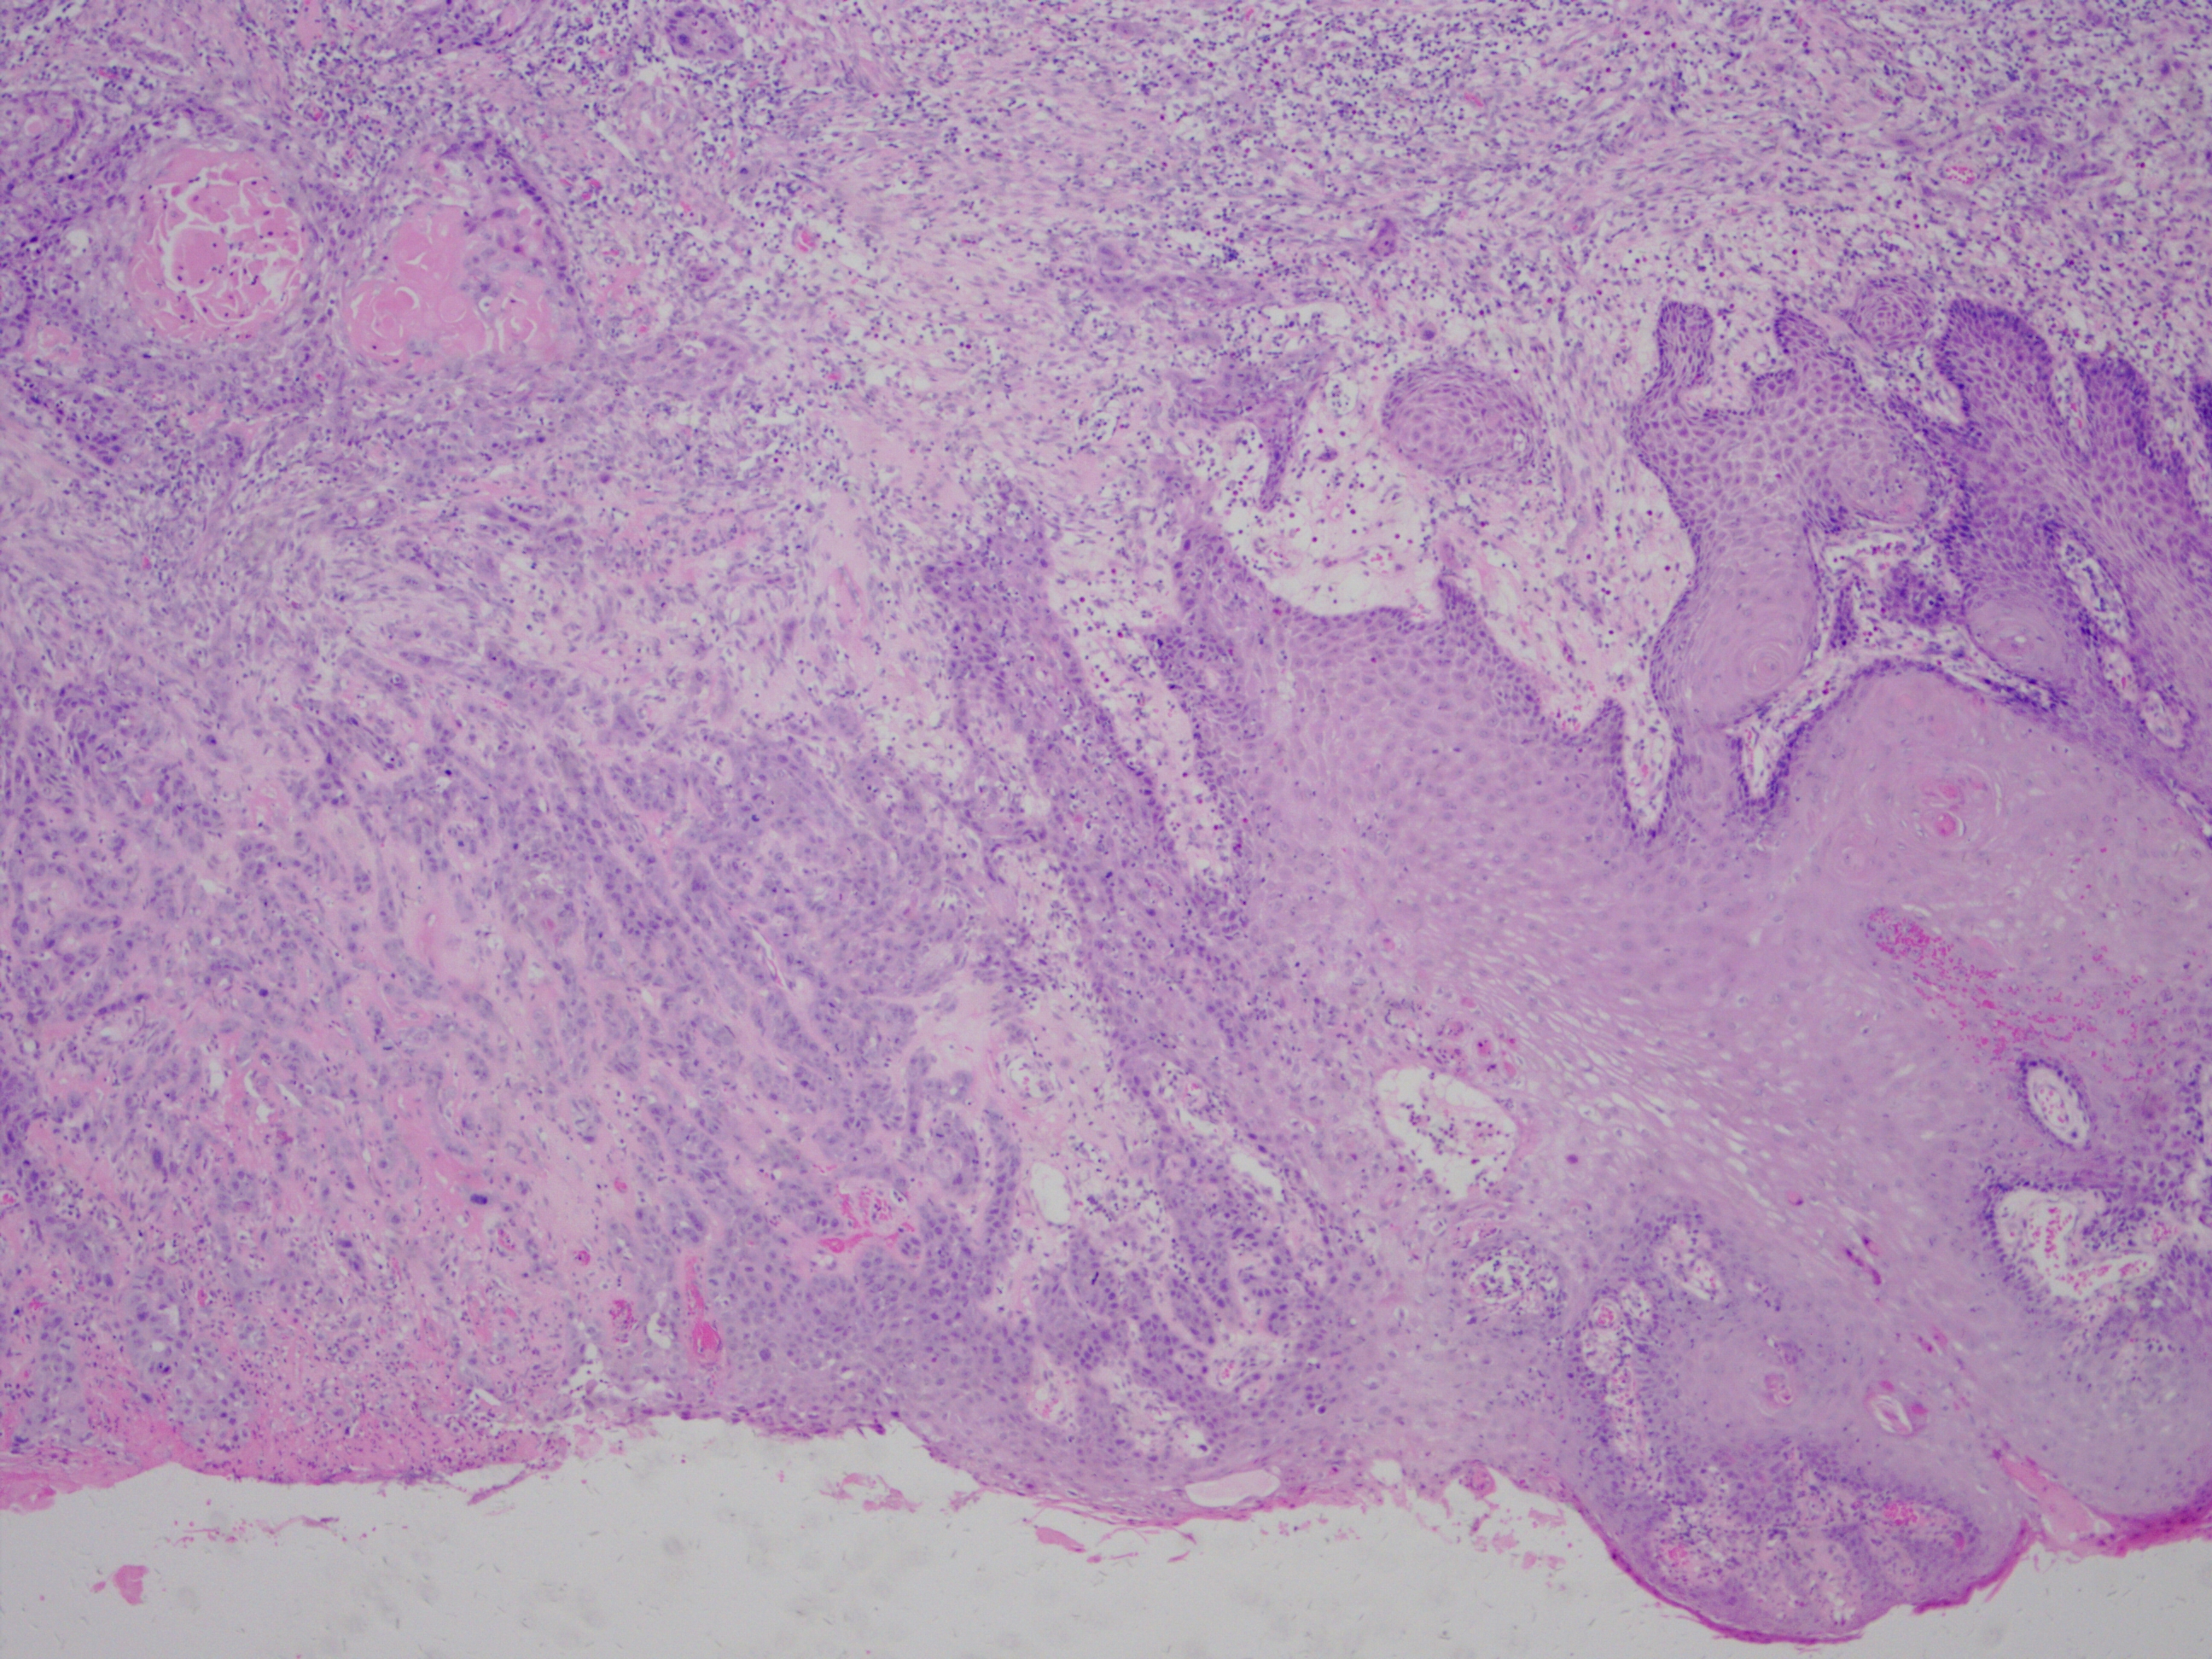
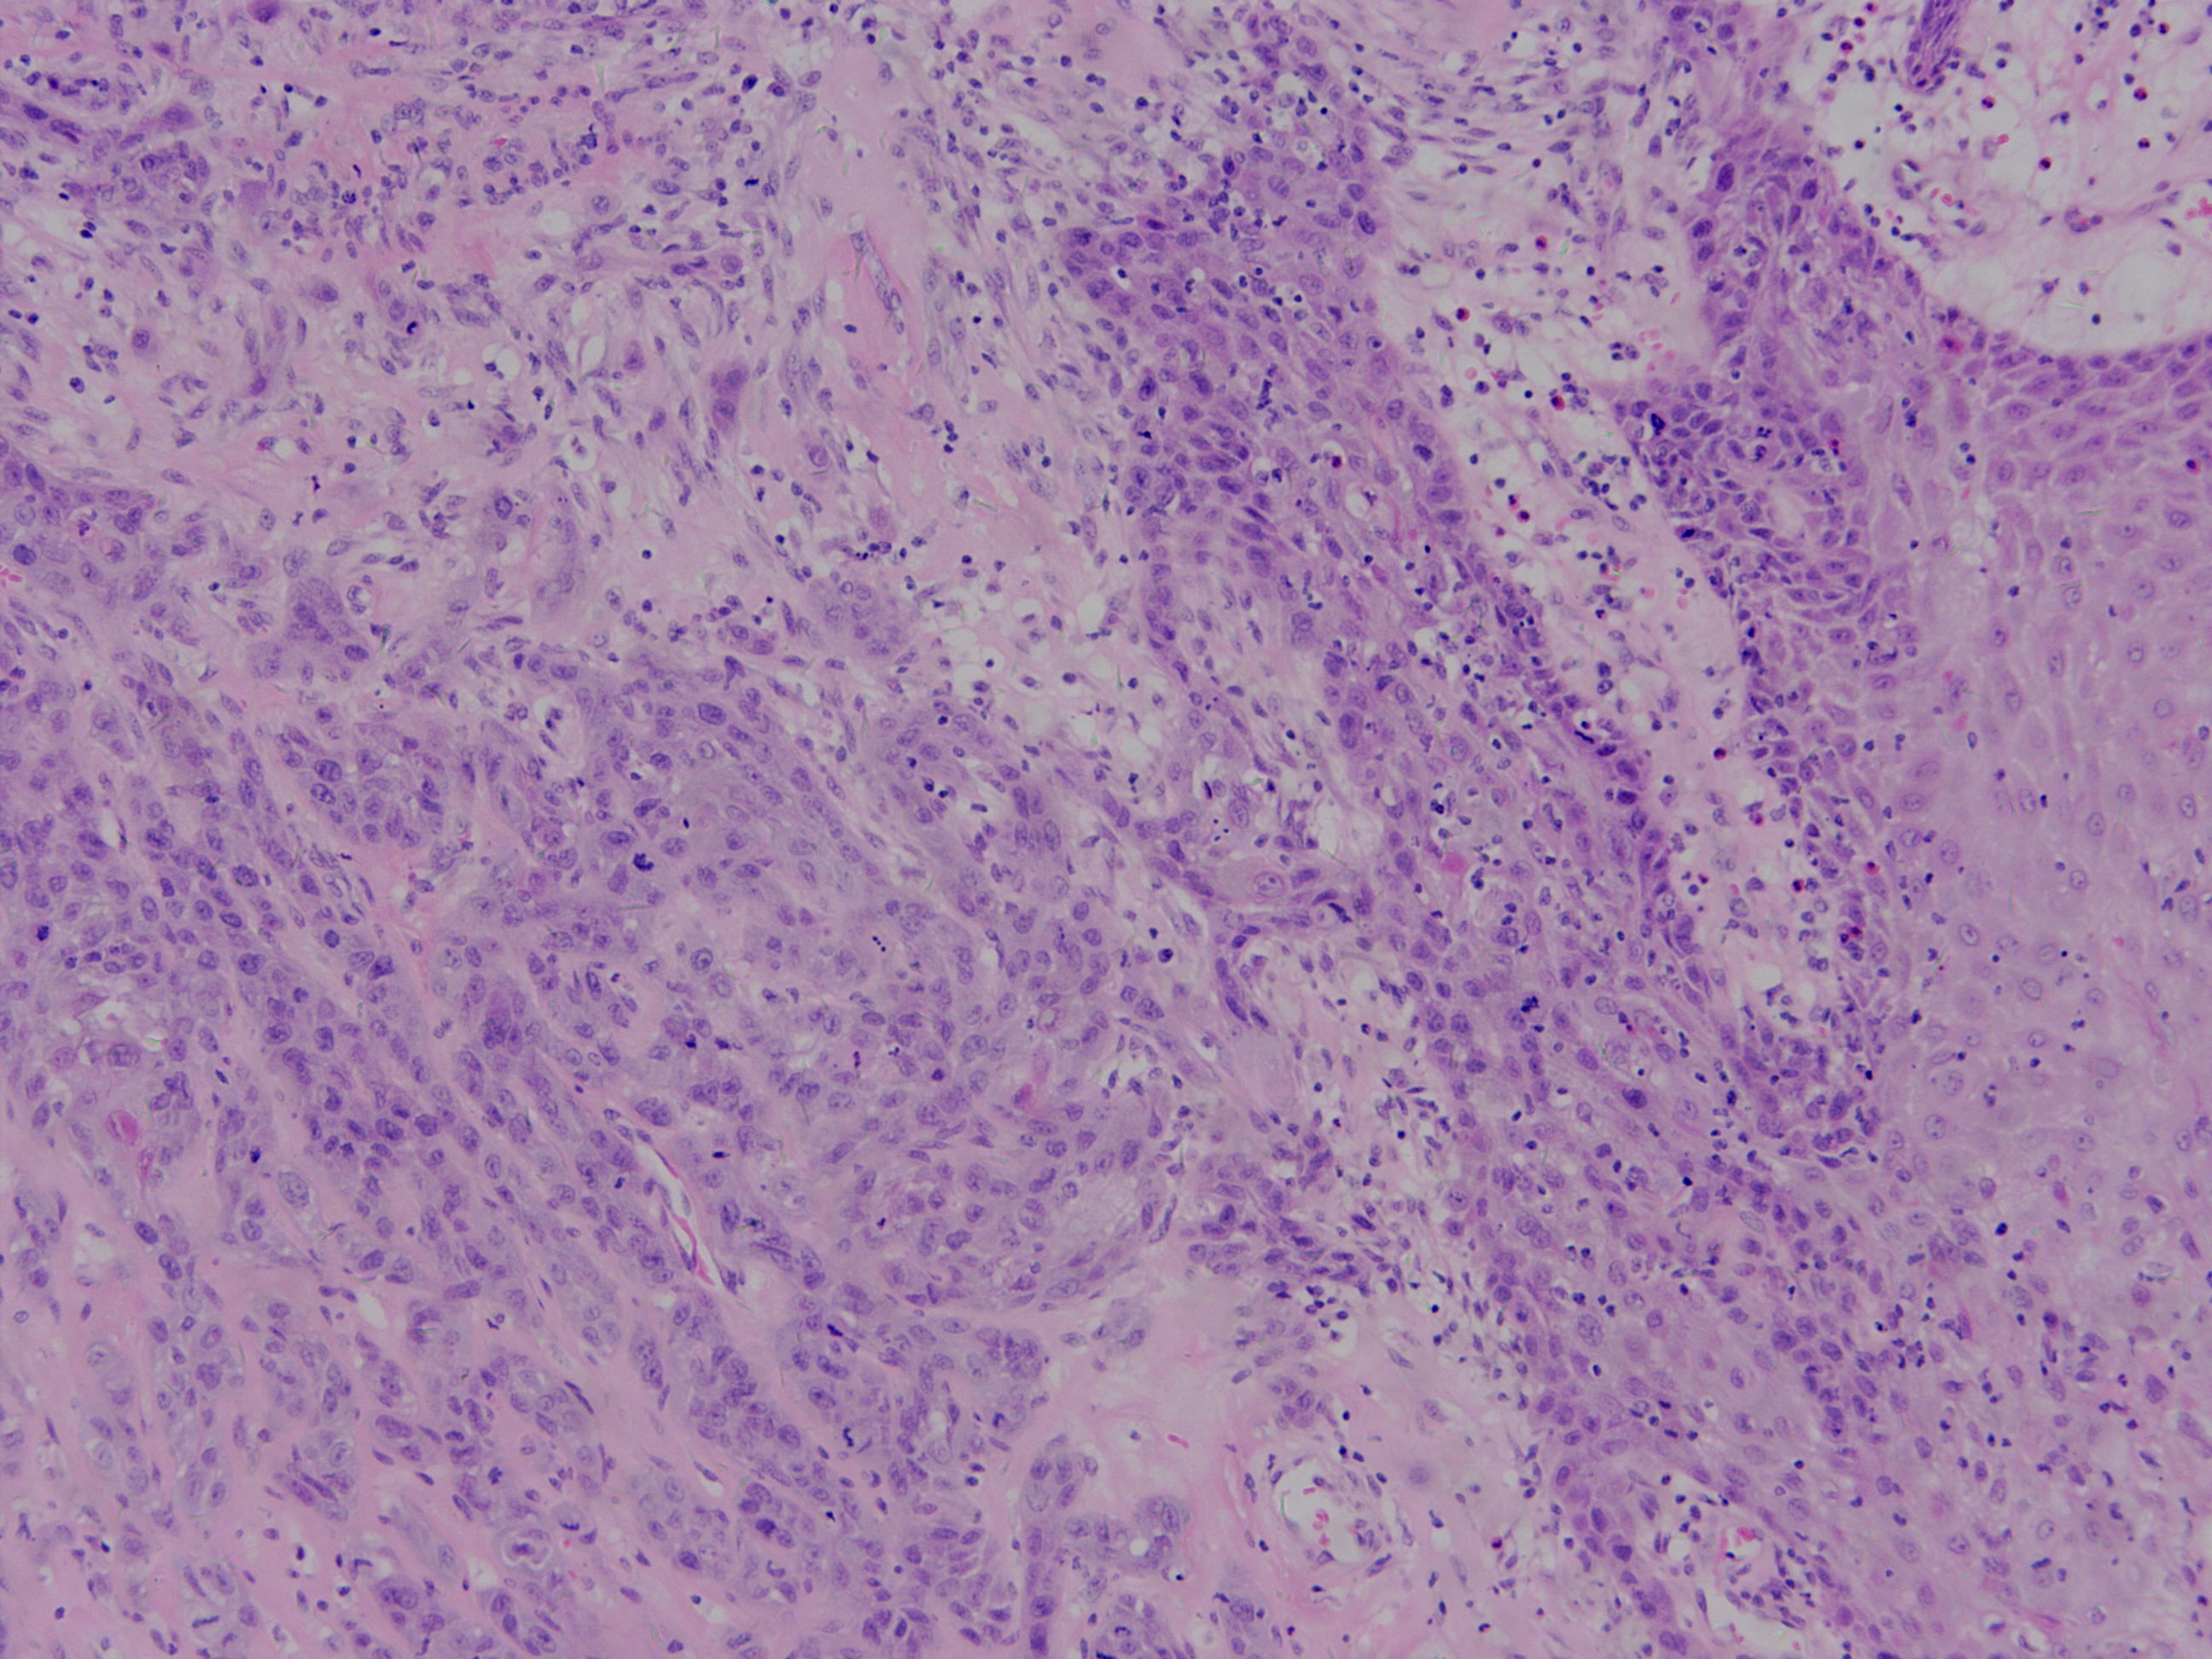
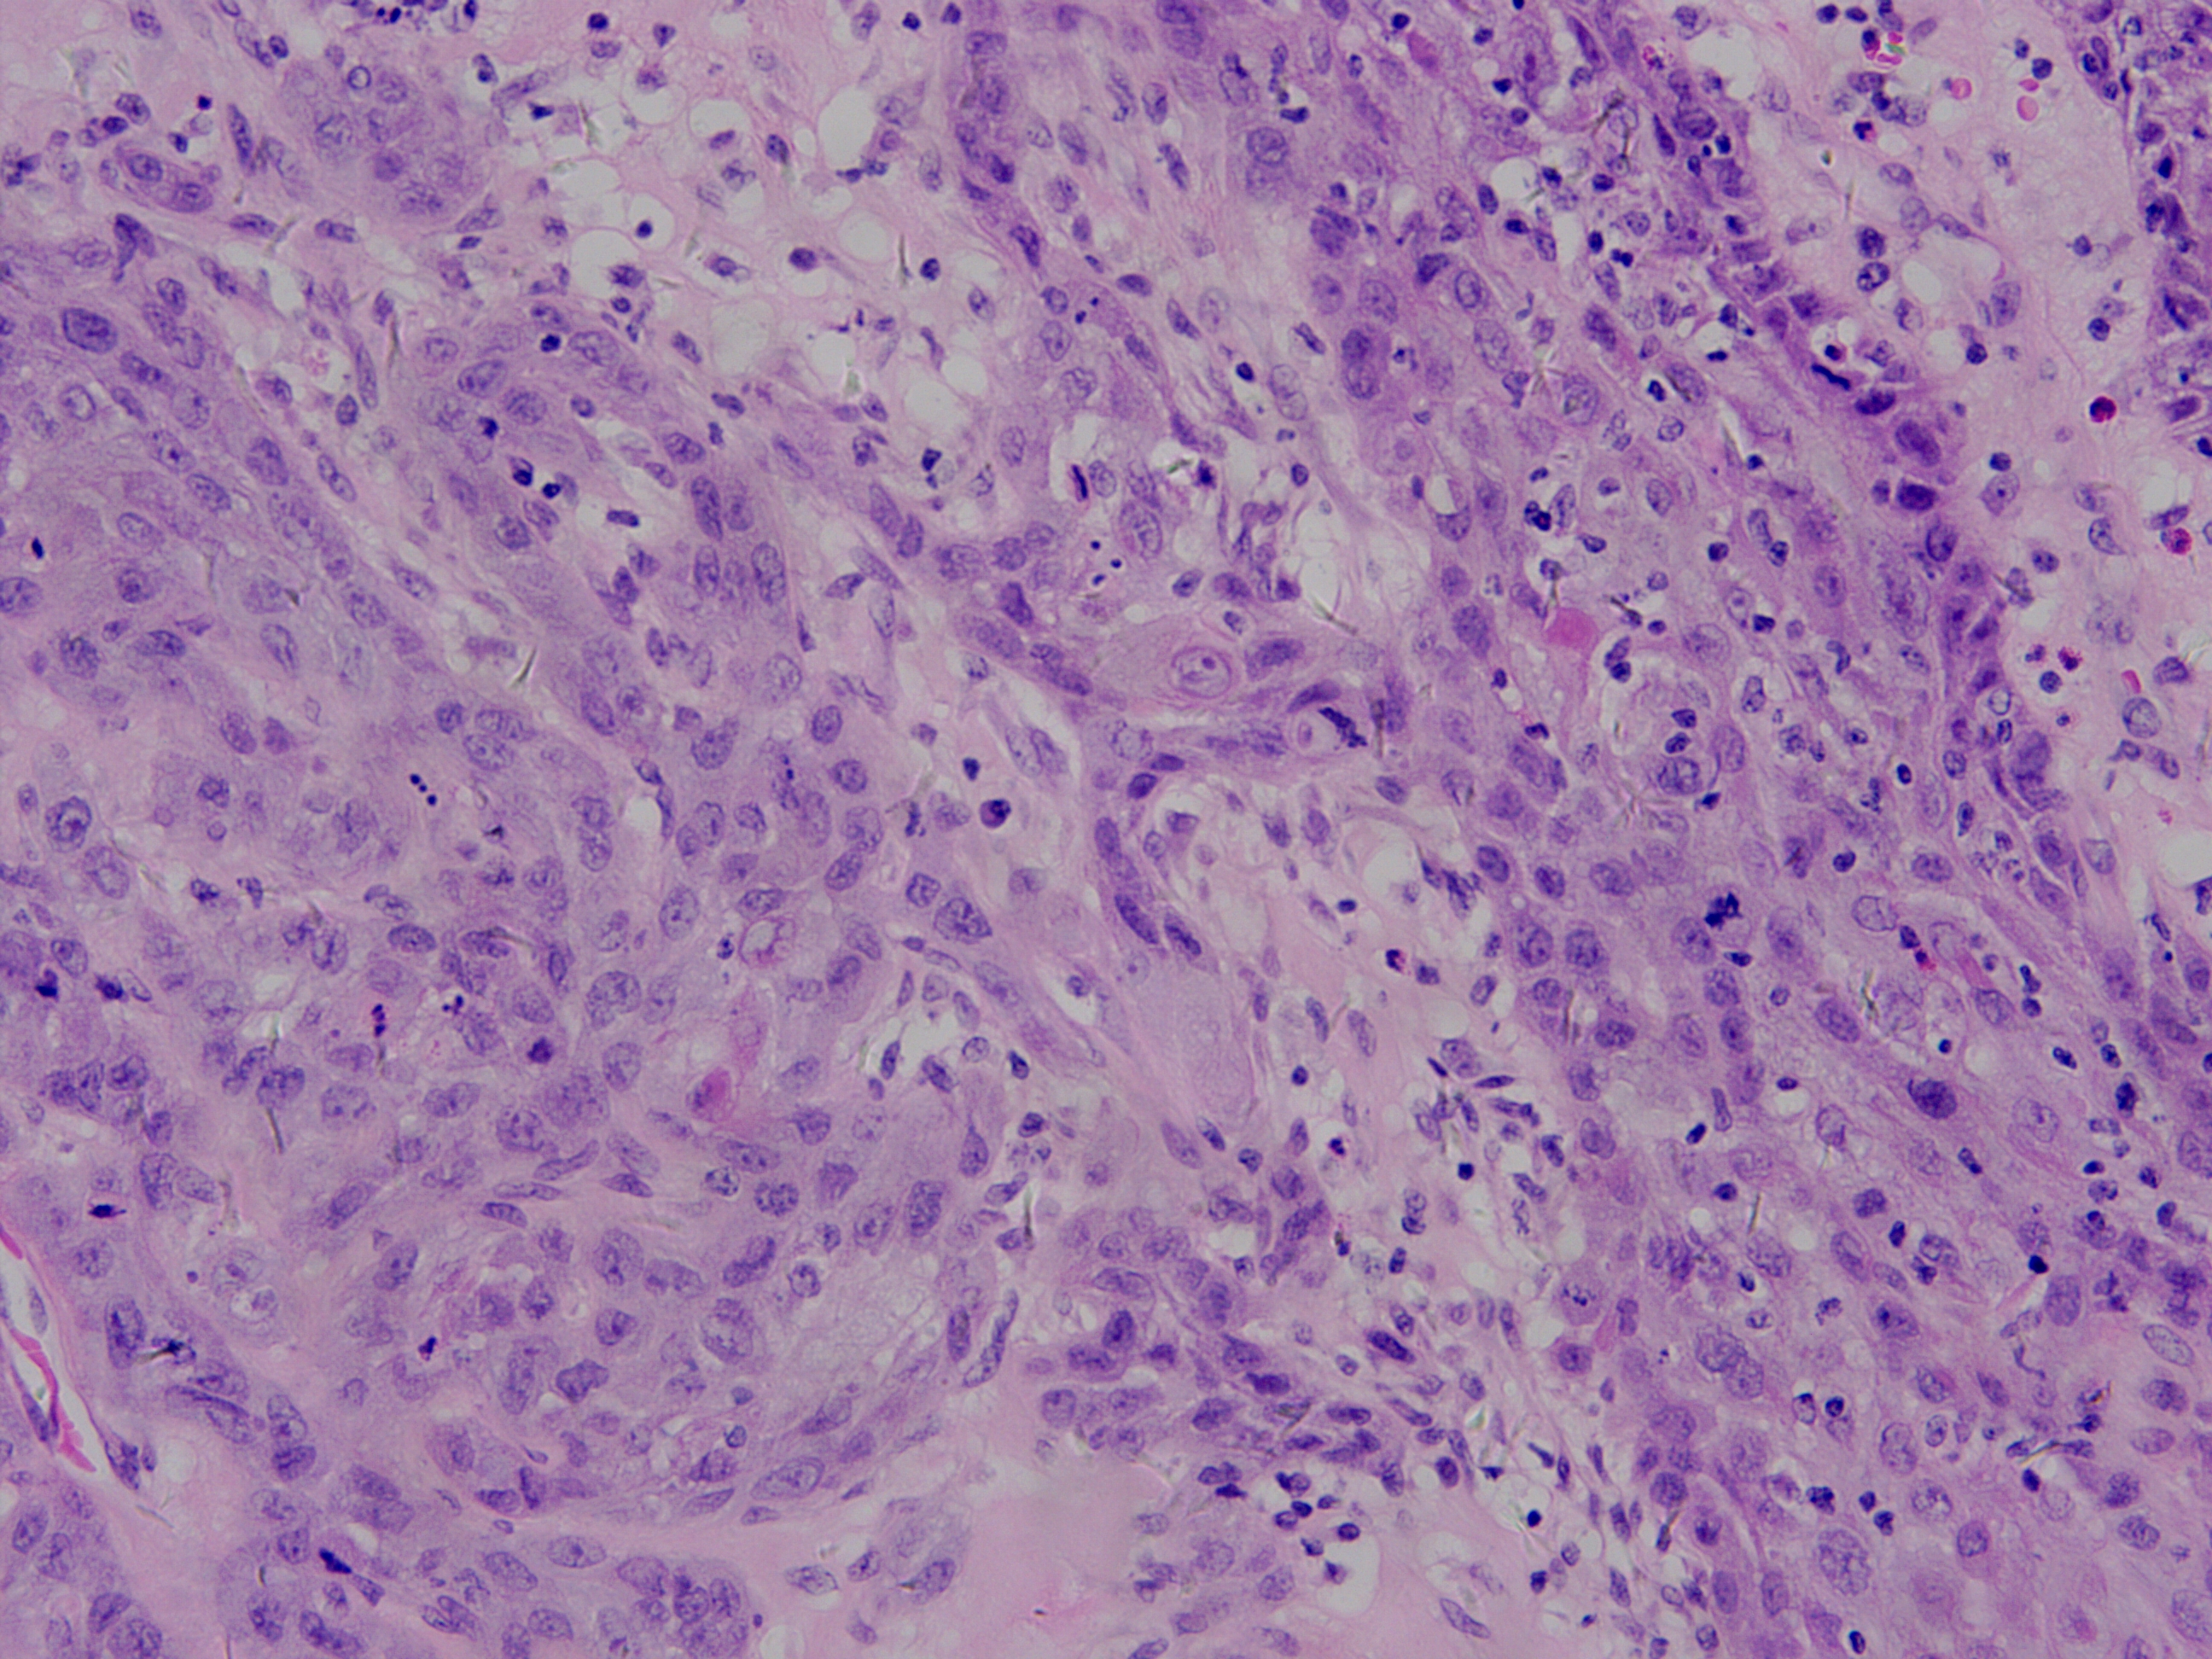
Formalin-fixed, paraffin-embedded tissue from the tongue, stained with H&E; three views of one area from the lesion using 4x, 10x and 20x objectives, in that order.
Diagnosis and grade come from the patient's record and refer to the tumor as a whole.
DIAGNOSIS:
Oral squamous cell carcinoma, poorly differentiated.